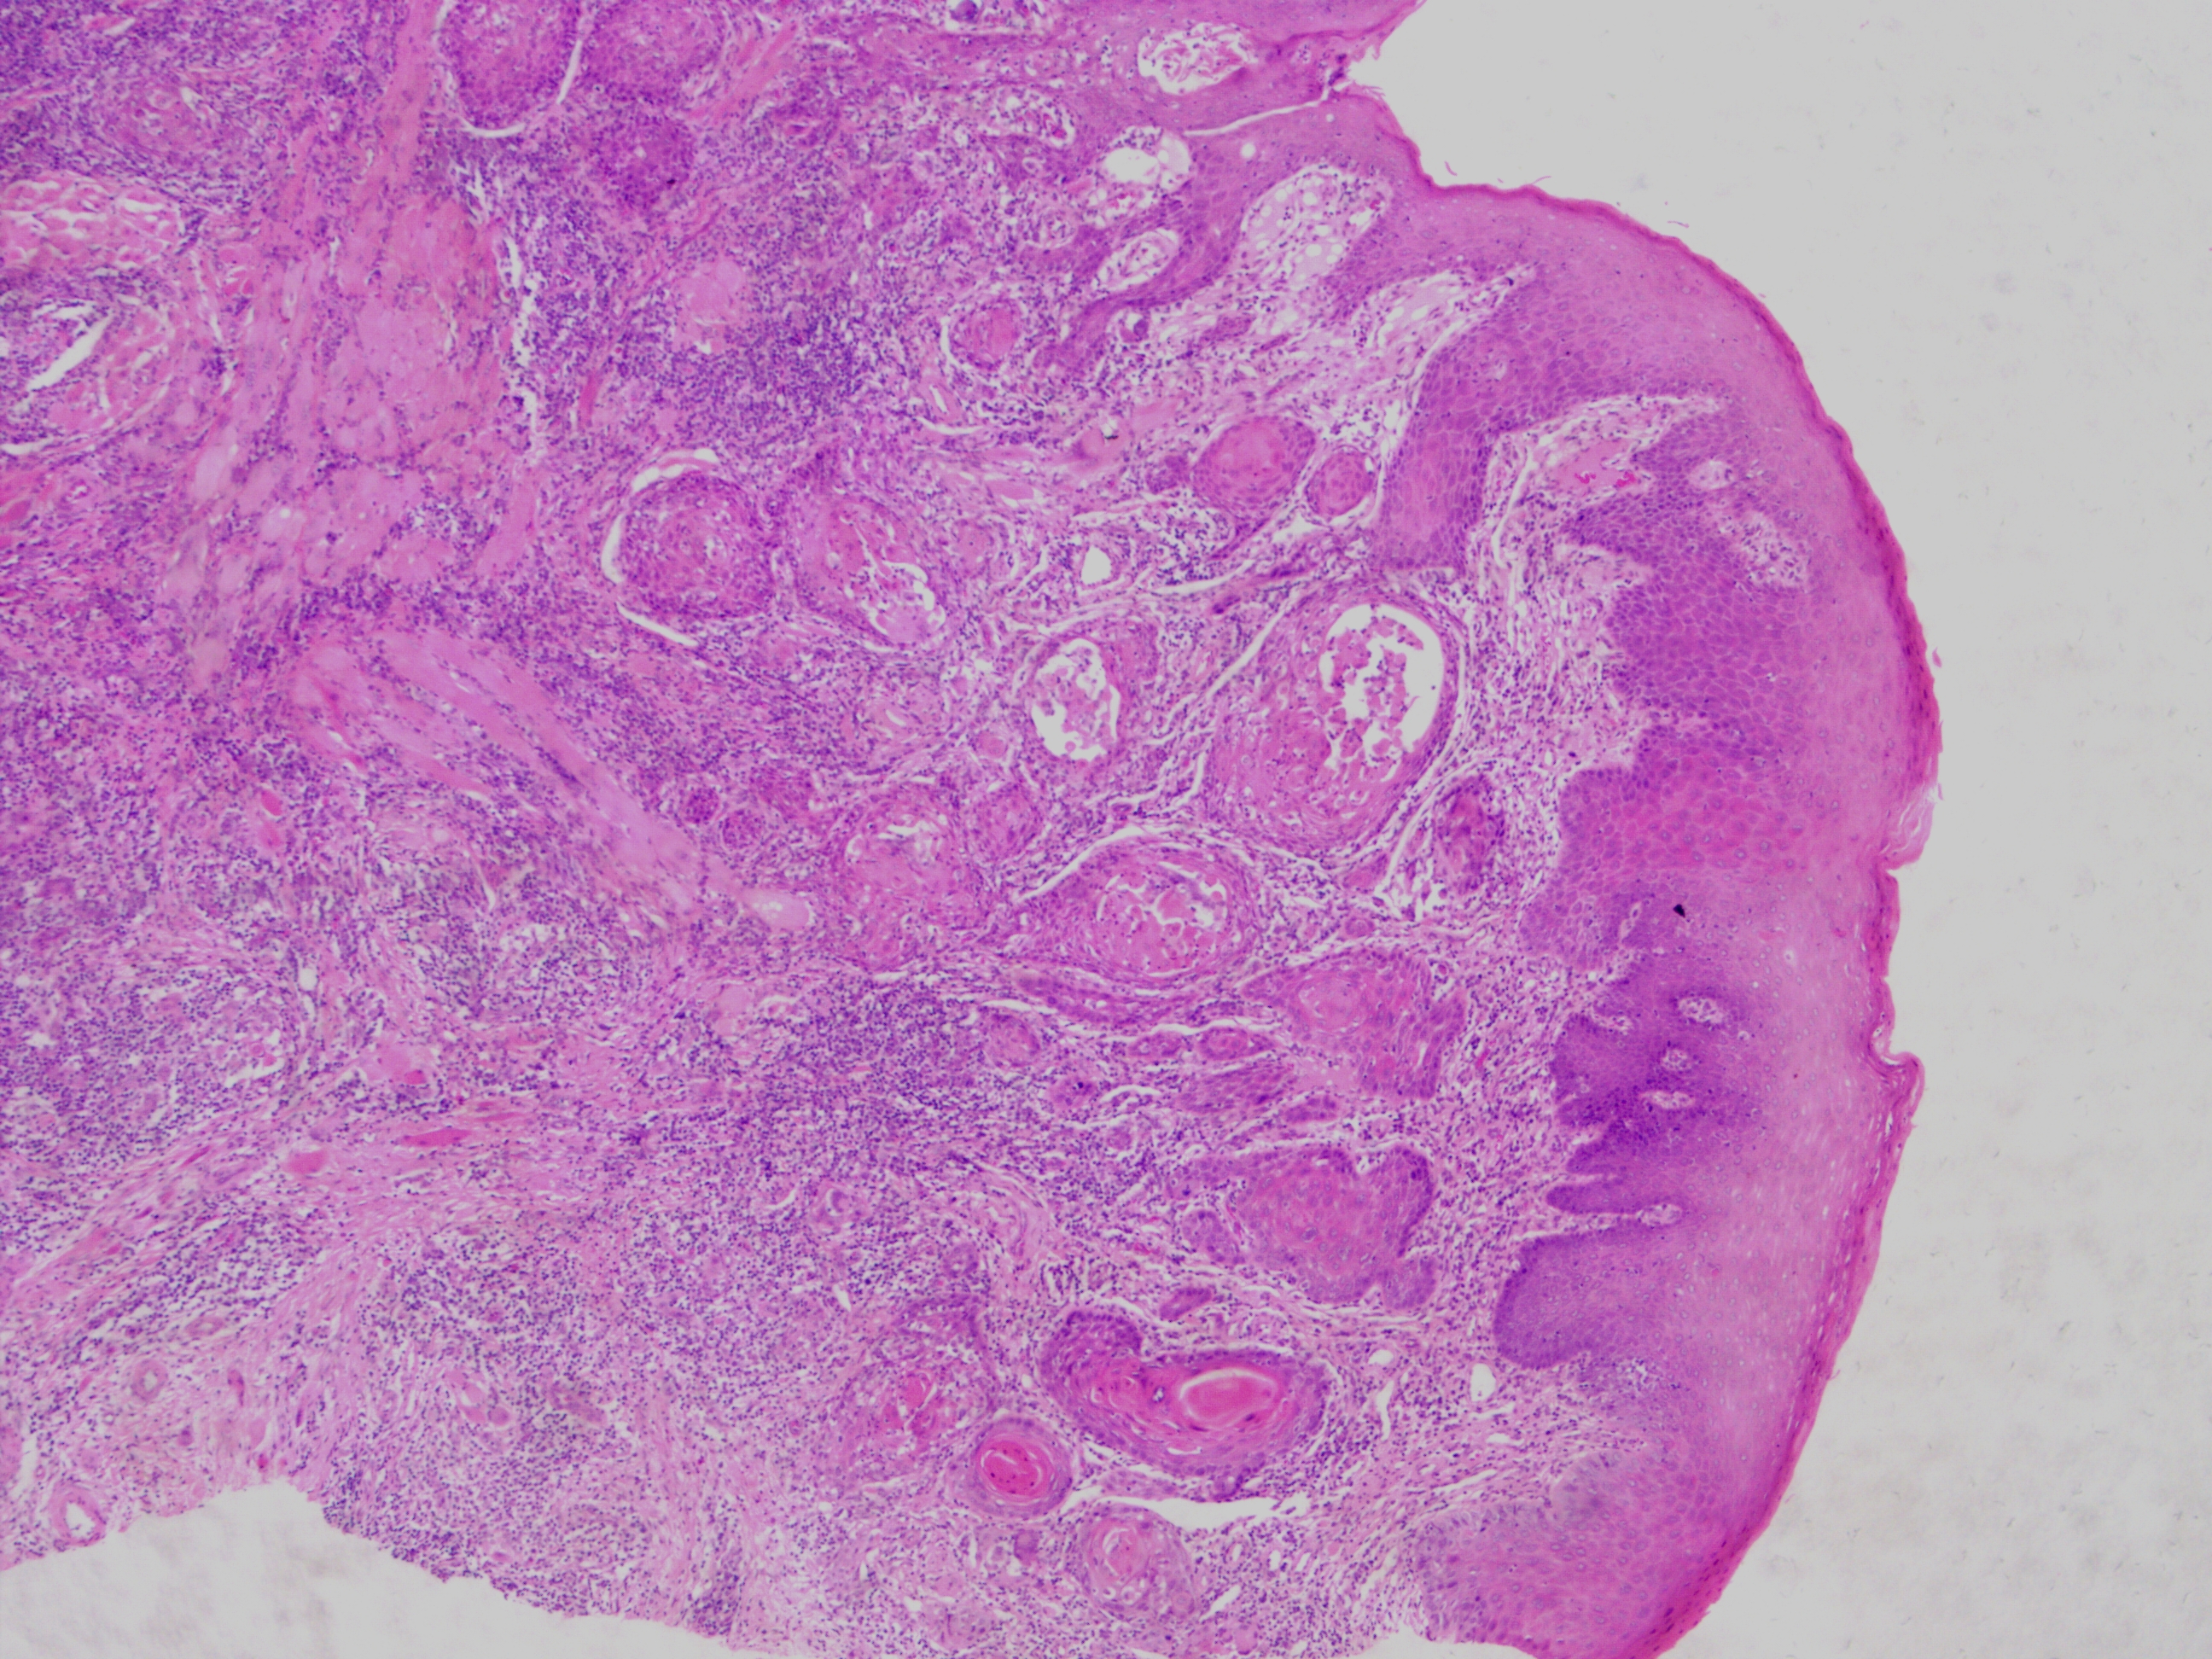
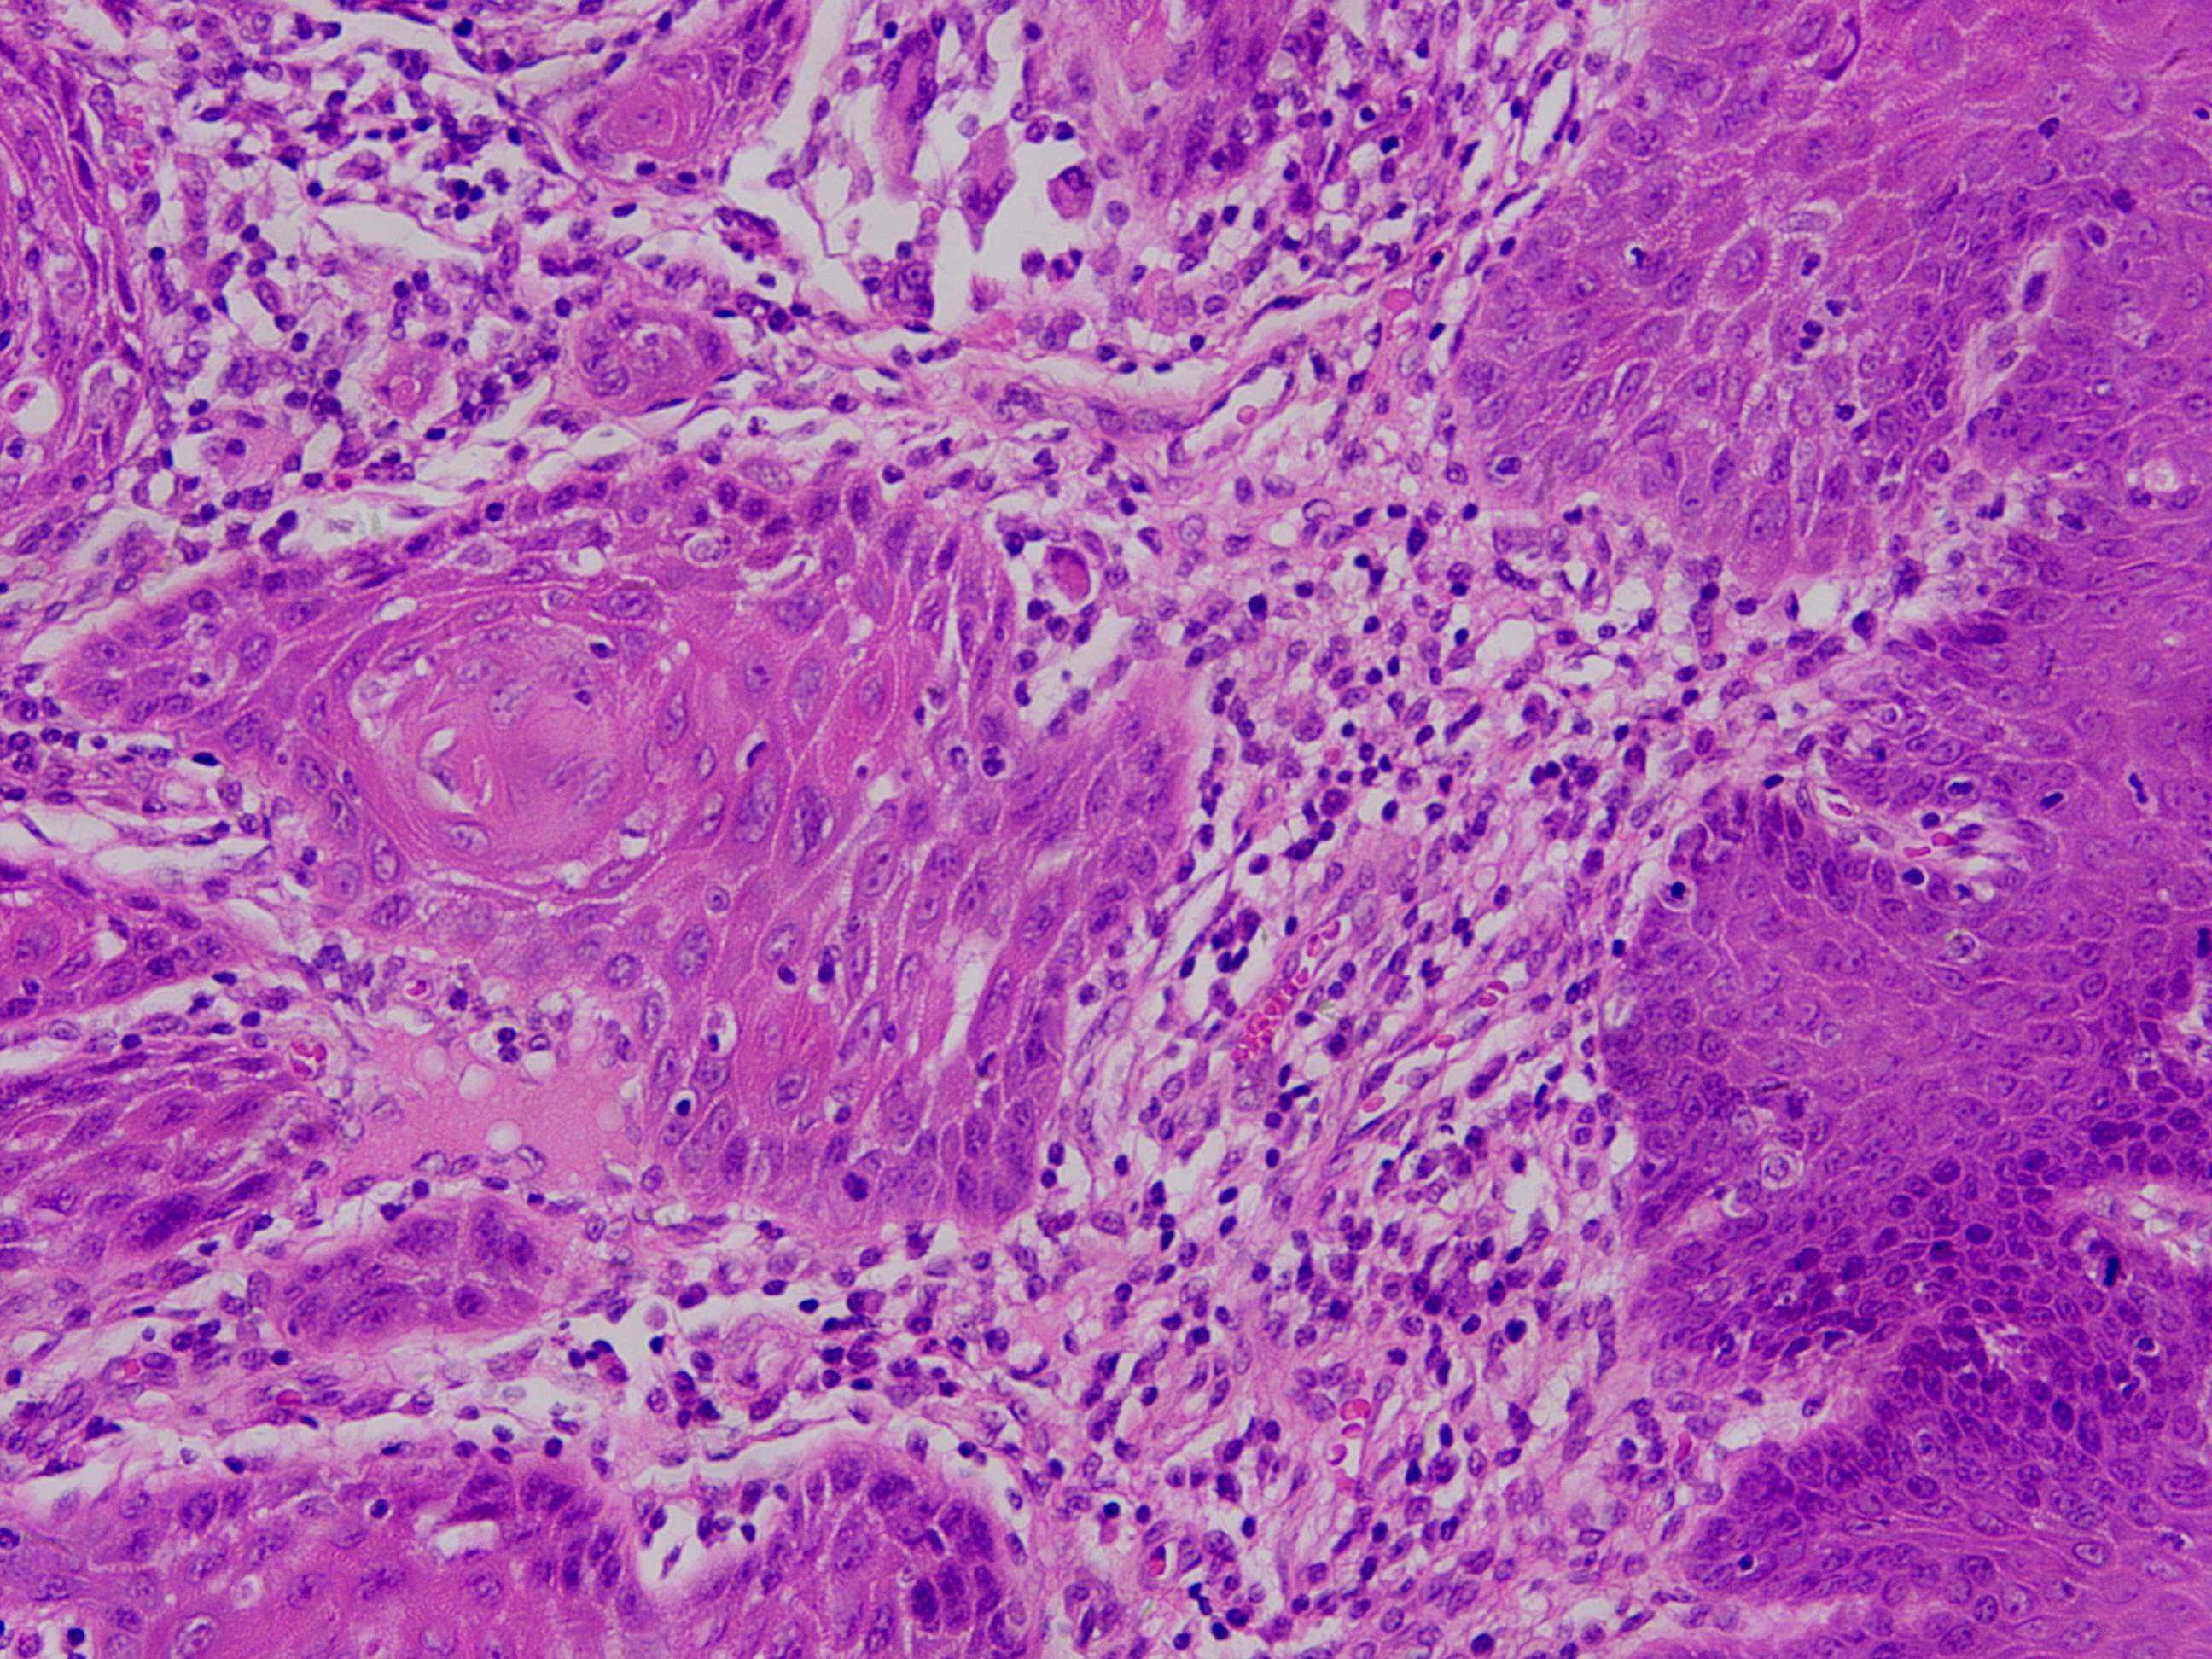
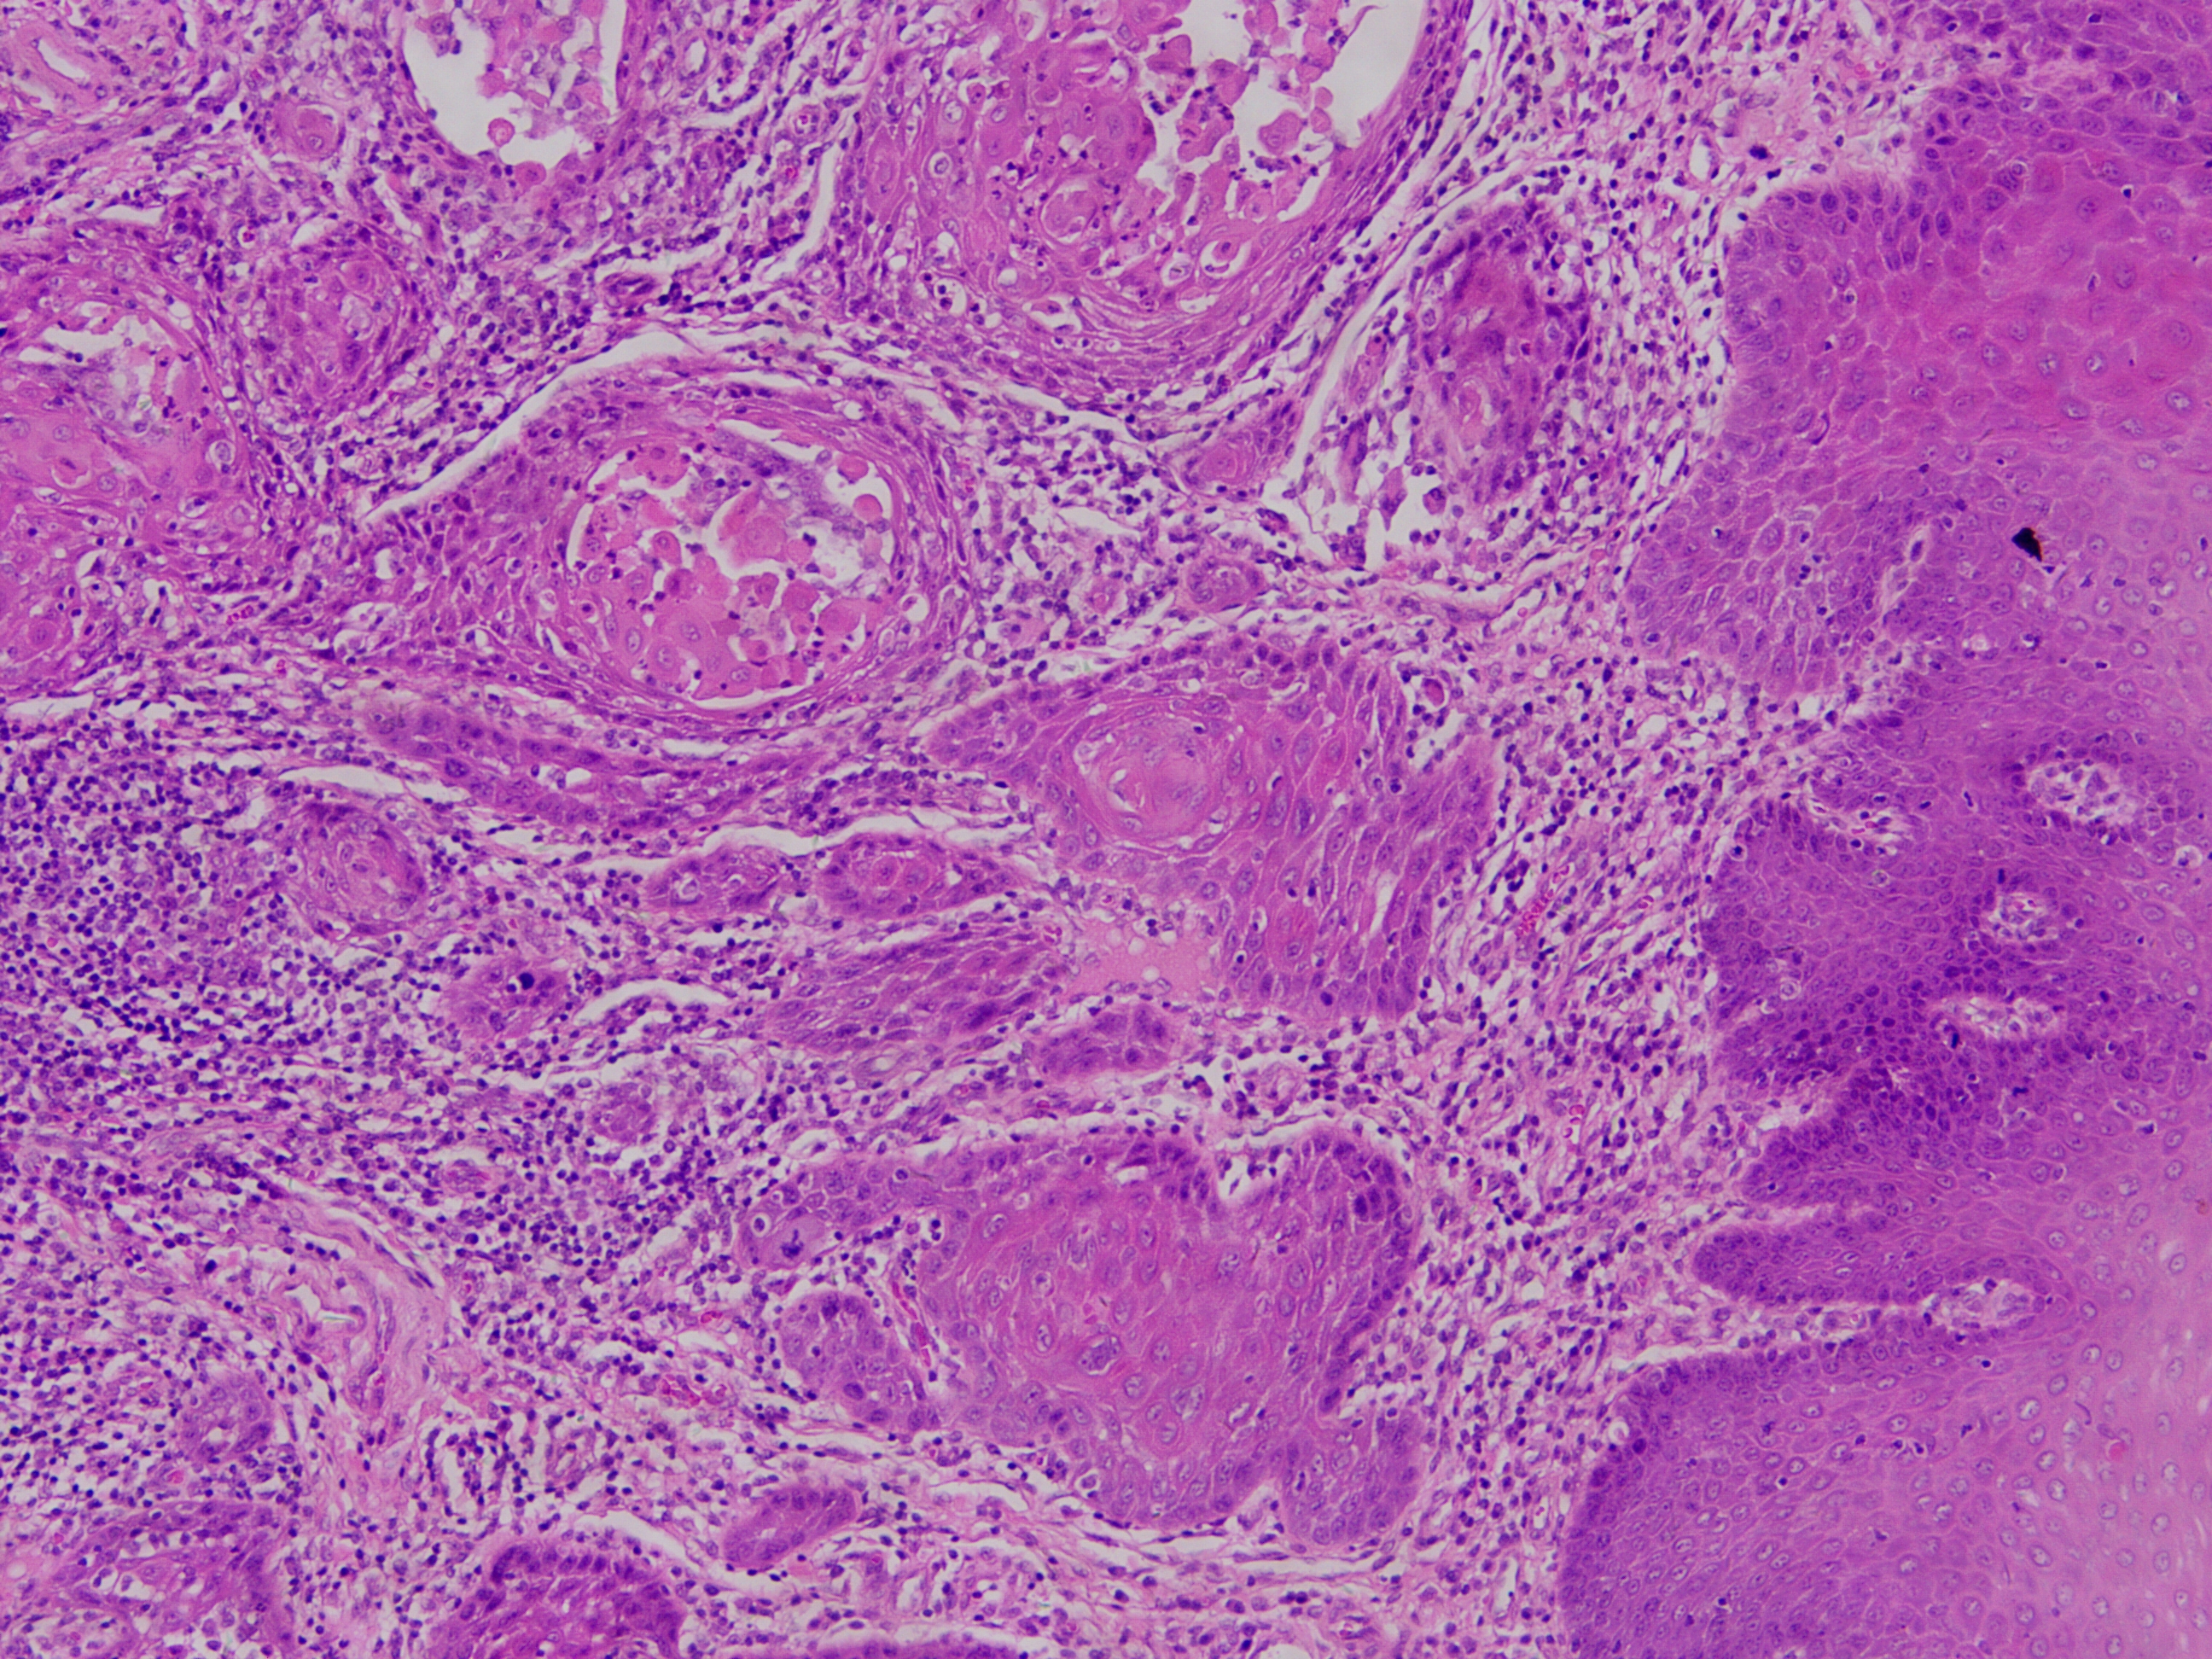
H&E section from the tongue showing the lesion at ×40, ×200 and ×100, in that order.
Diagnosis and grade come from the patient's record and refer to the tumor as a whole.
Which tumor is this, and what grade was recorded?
Squamous cell carcinoma, well differentiated.